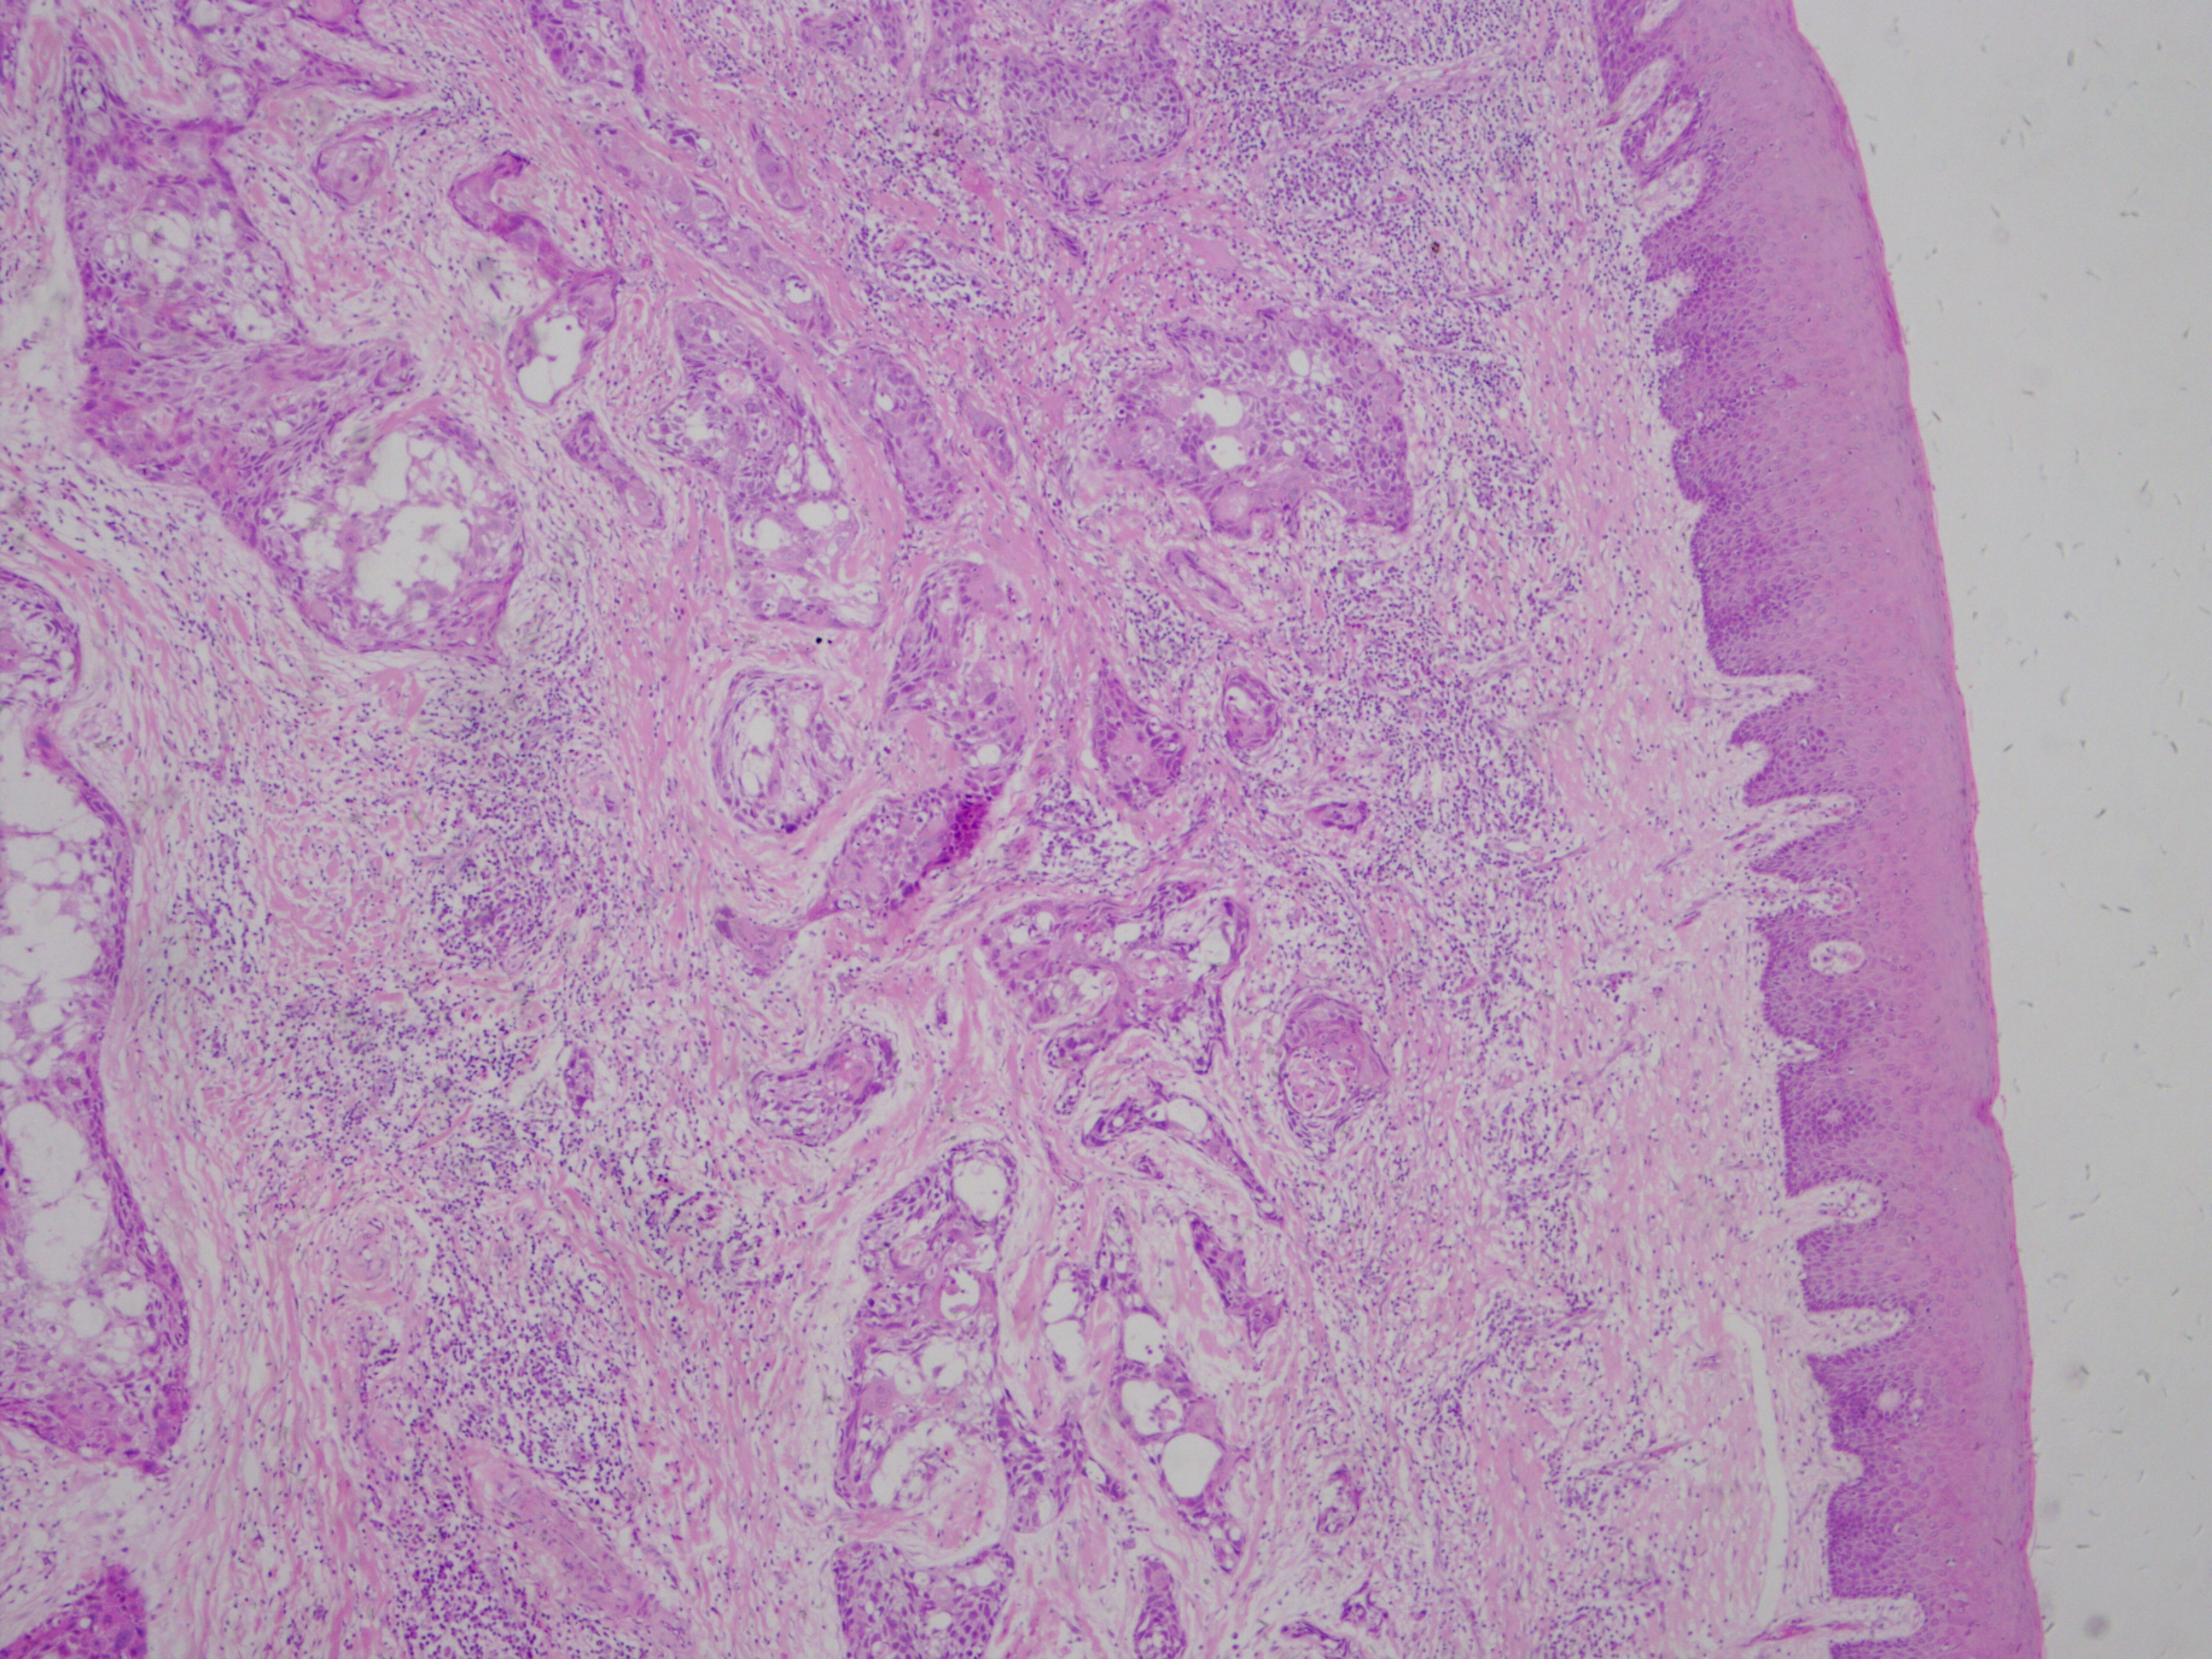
(H&E, original magnification ×40)
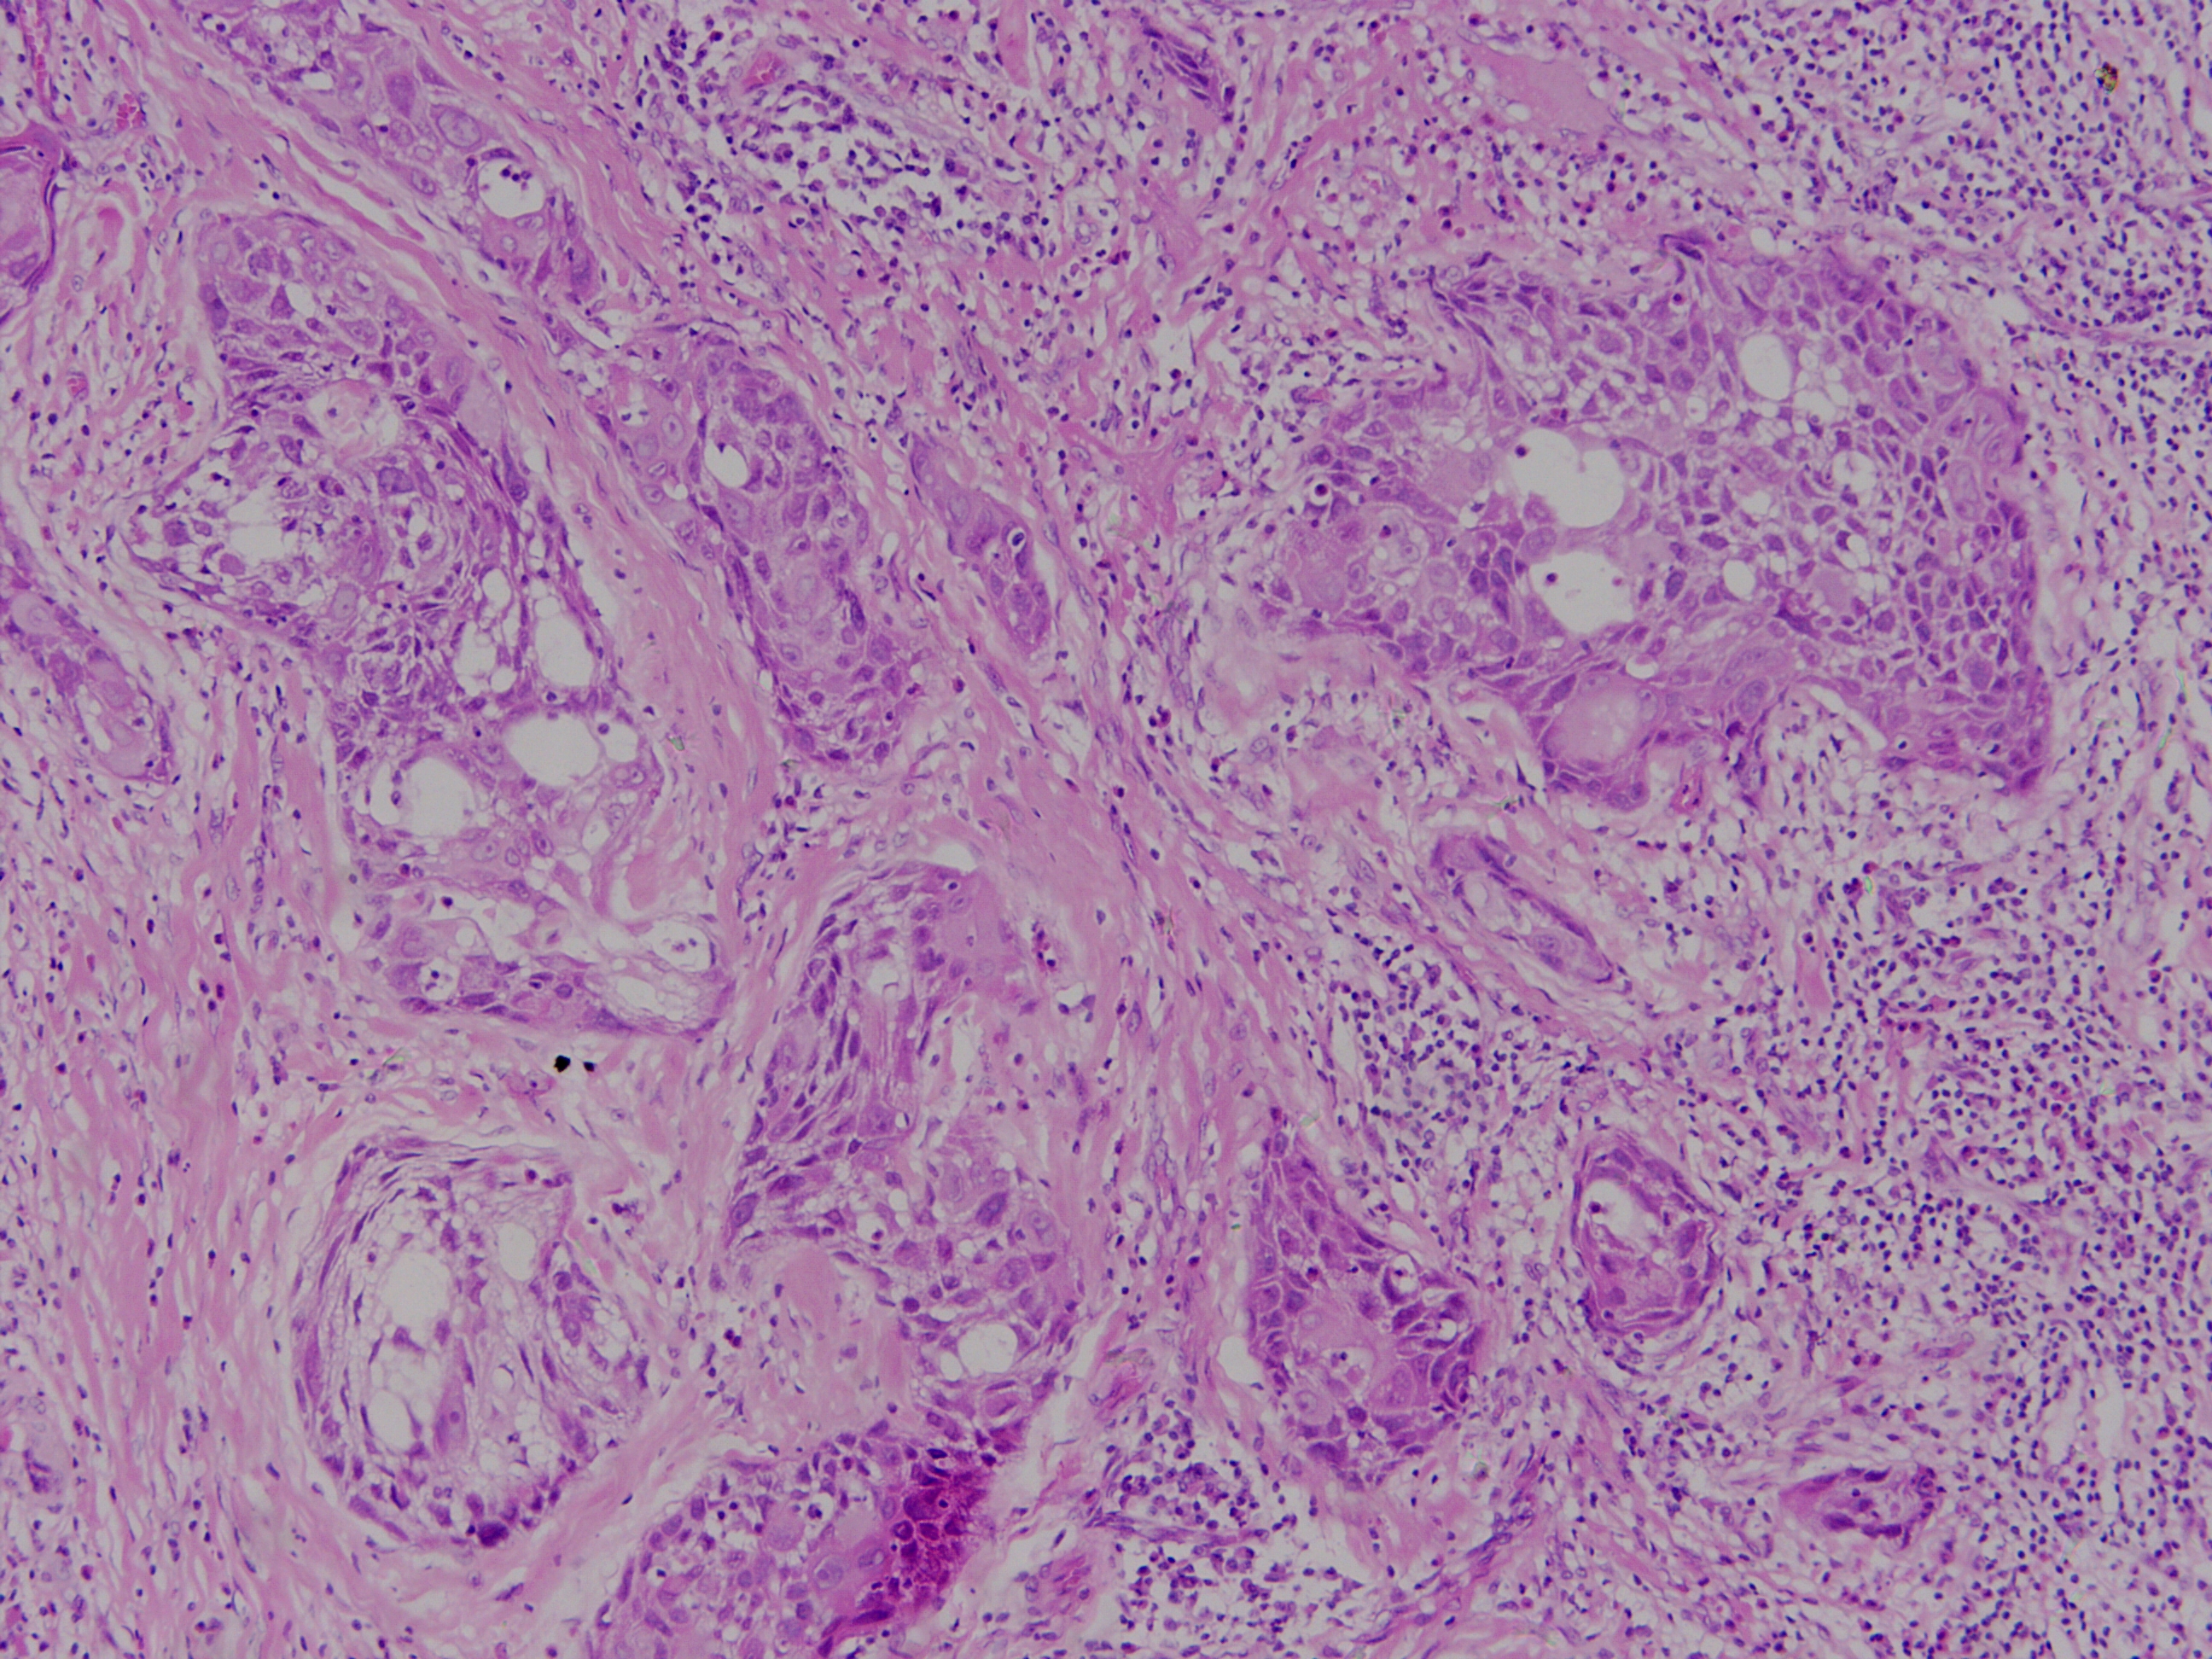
(H&E, original magnification ×100)
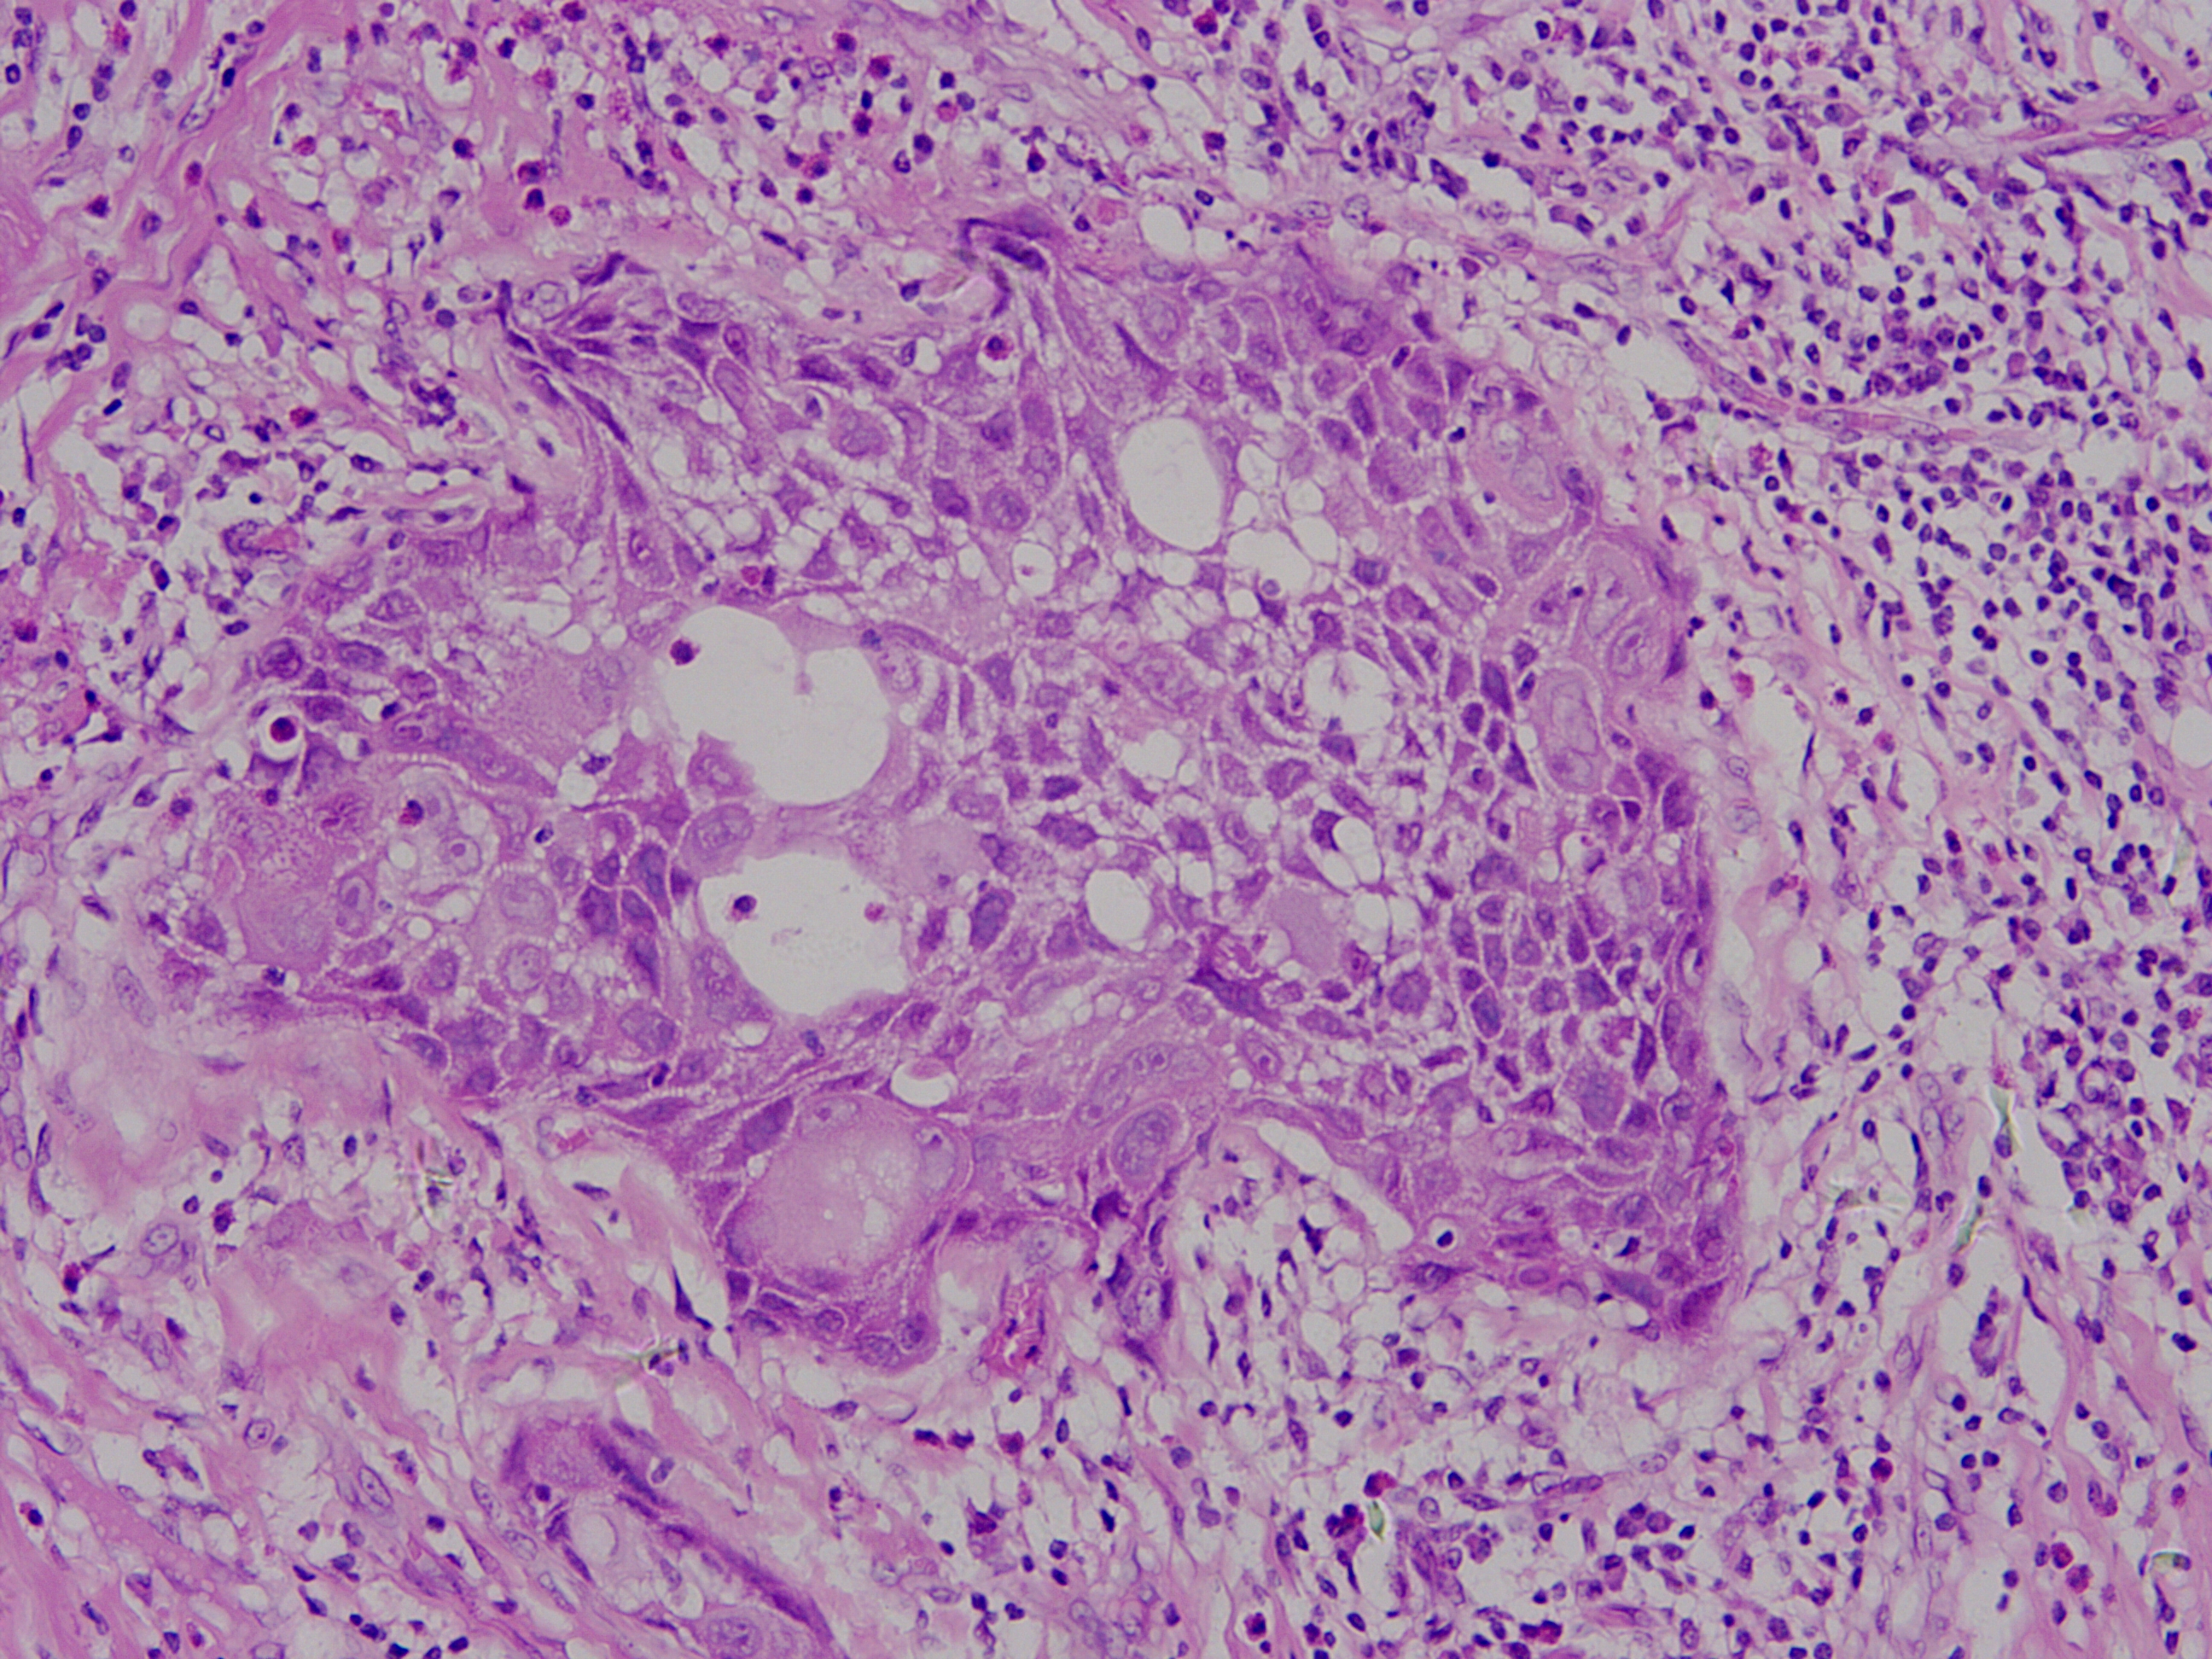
(H&E, original magnification ×200)
Hematoxylin and eosin section from the gingiva or jaw, with the lesion photographed through the microscope.
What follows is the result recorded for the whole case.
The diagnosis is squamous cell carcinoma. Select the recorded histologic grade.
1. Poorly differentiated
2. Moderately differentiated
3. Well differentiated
Moderately differentiated (option 2).